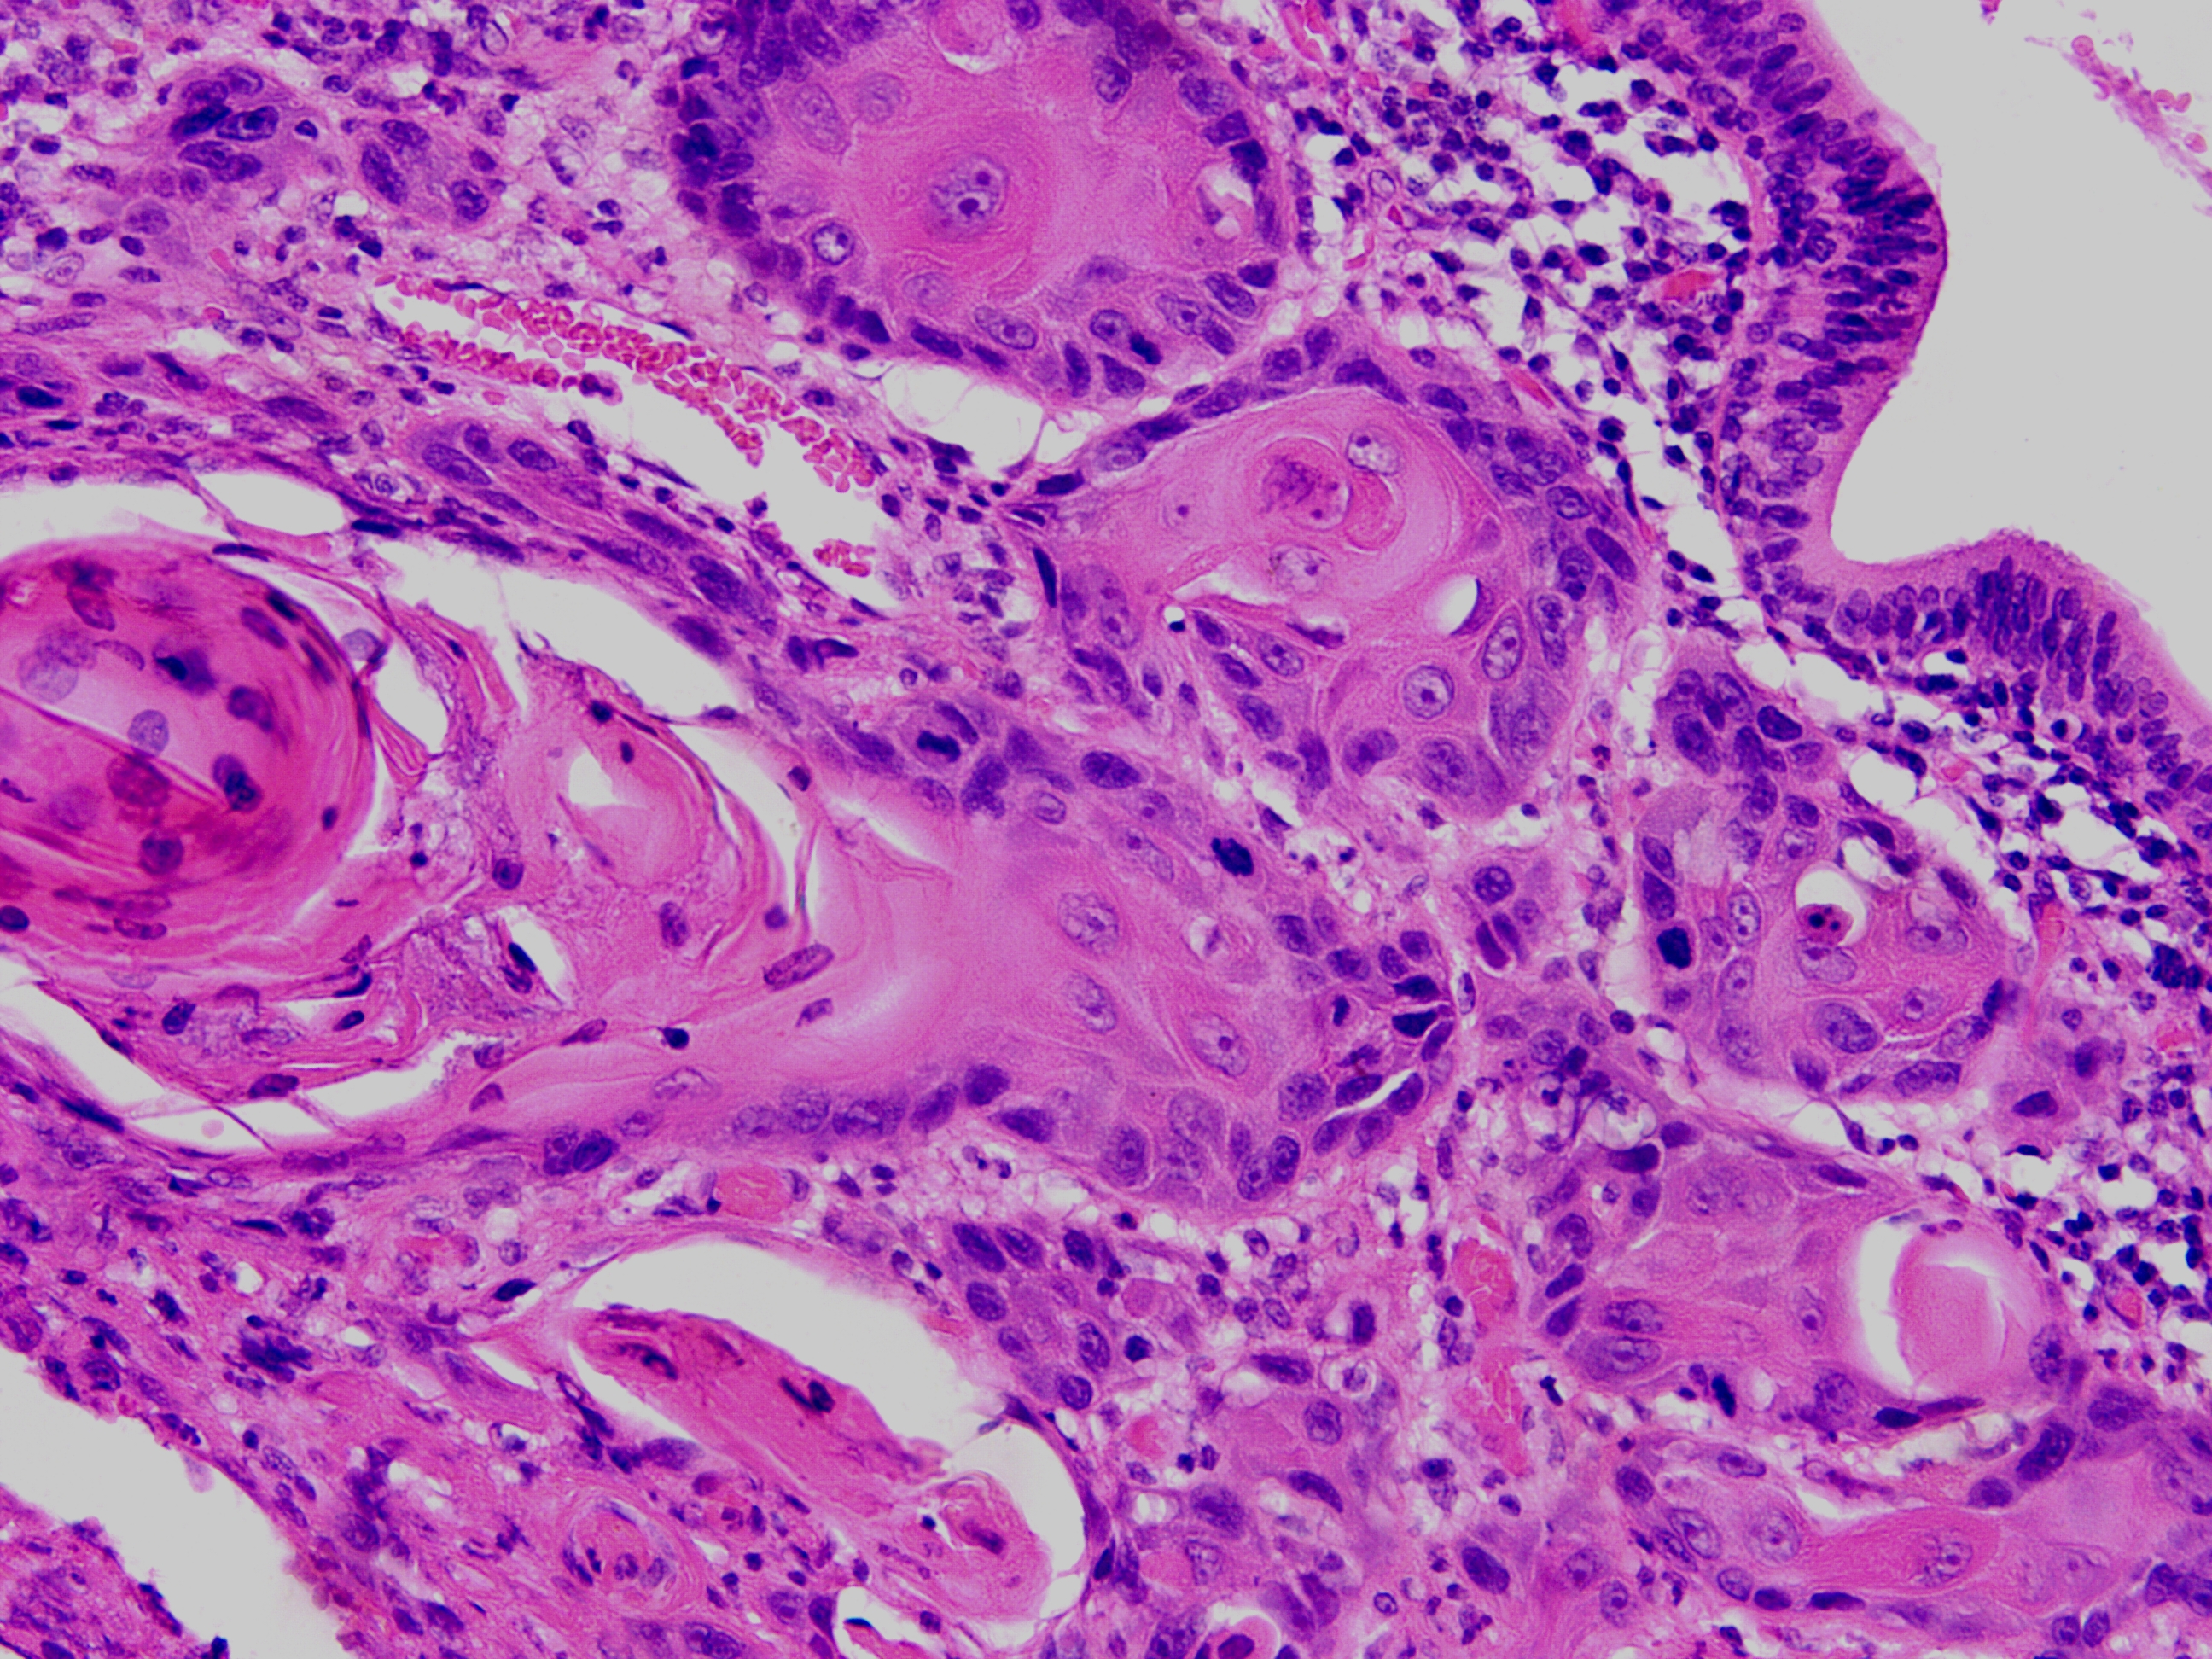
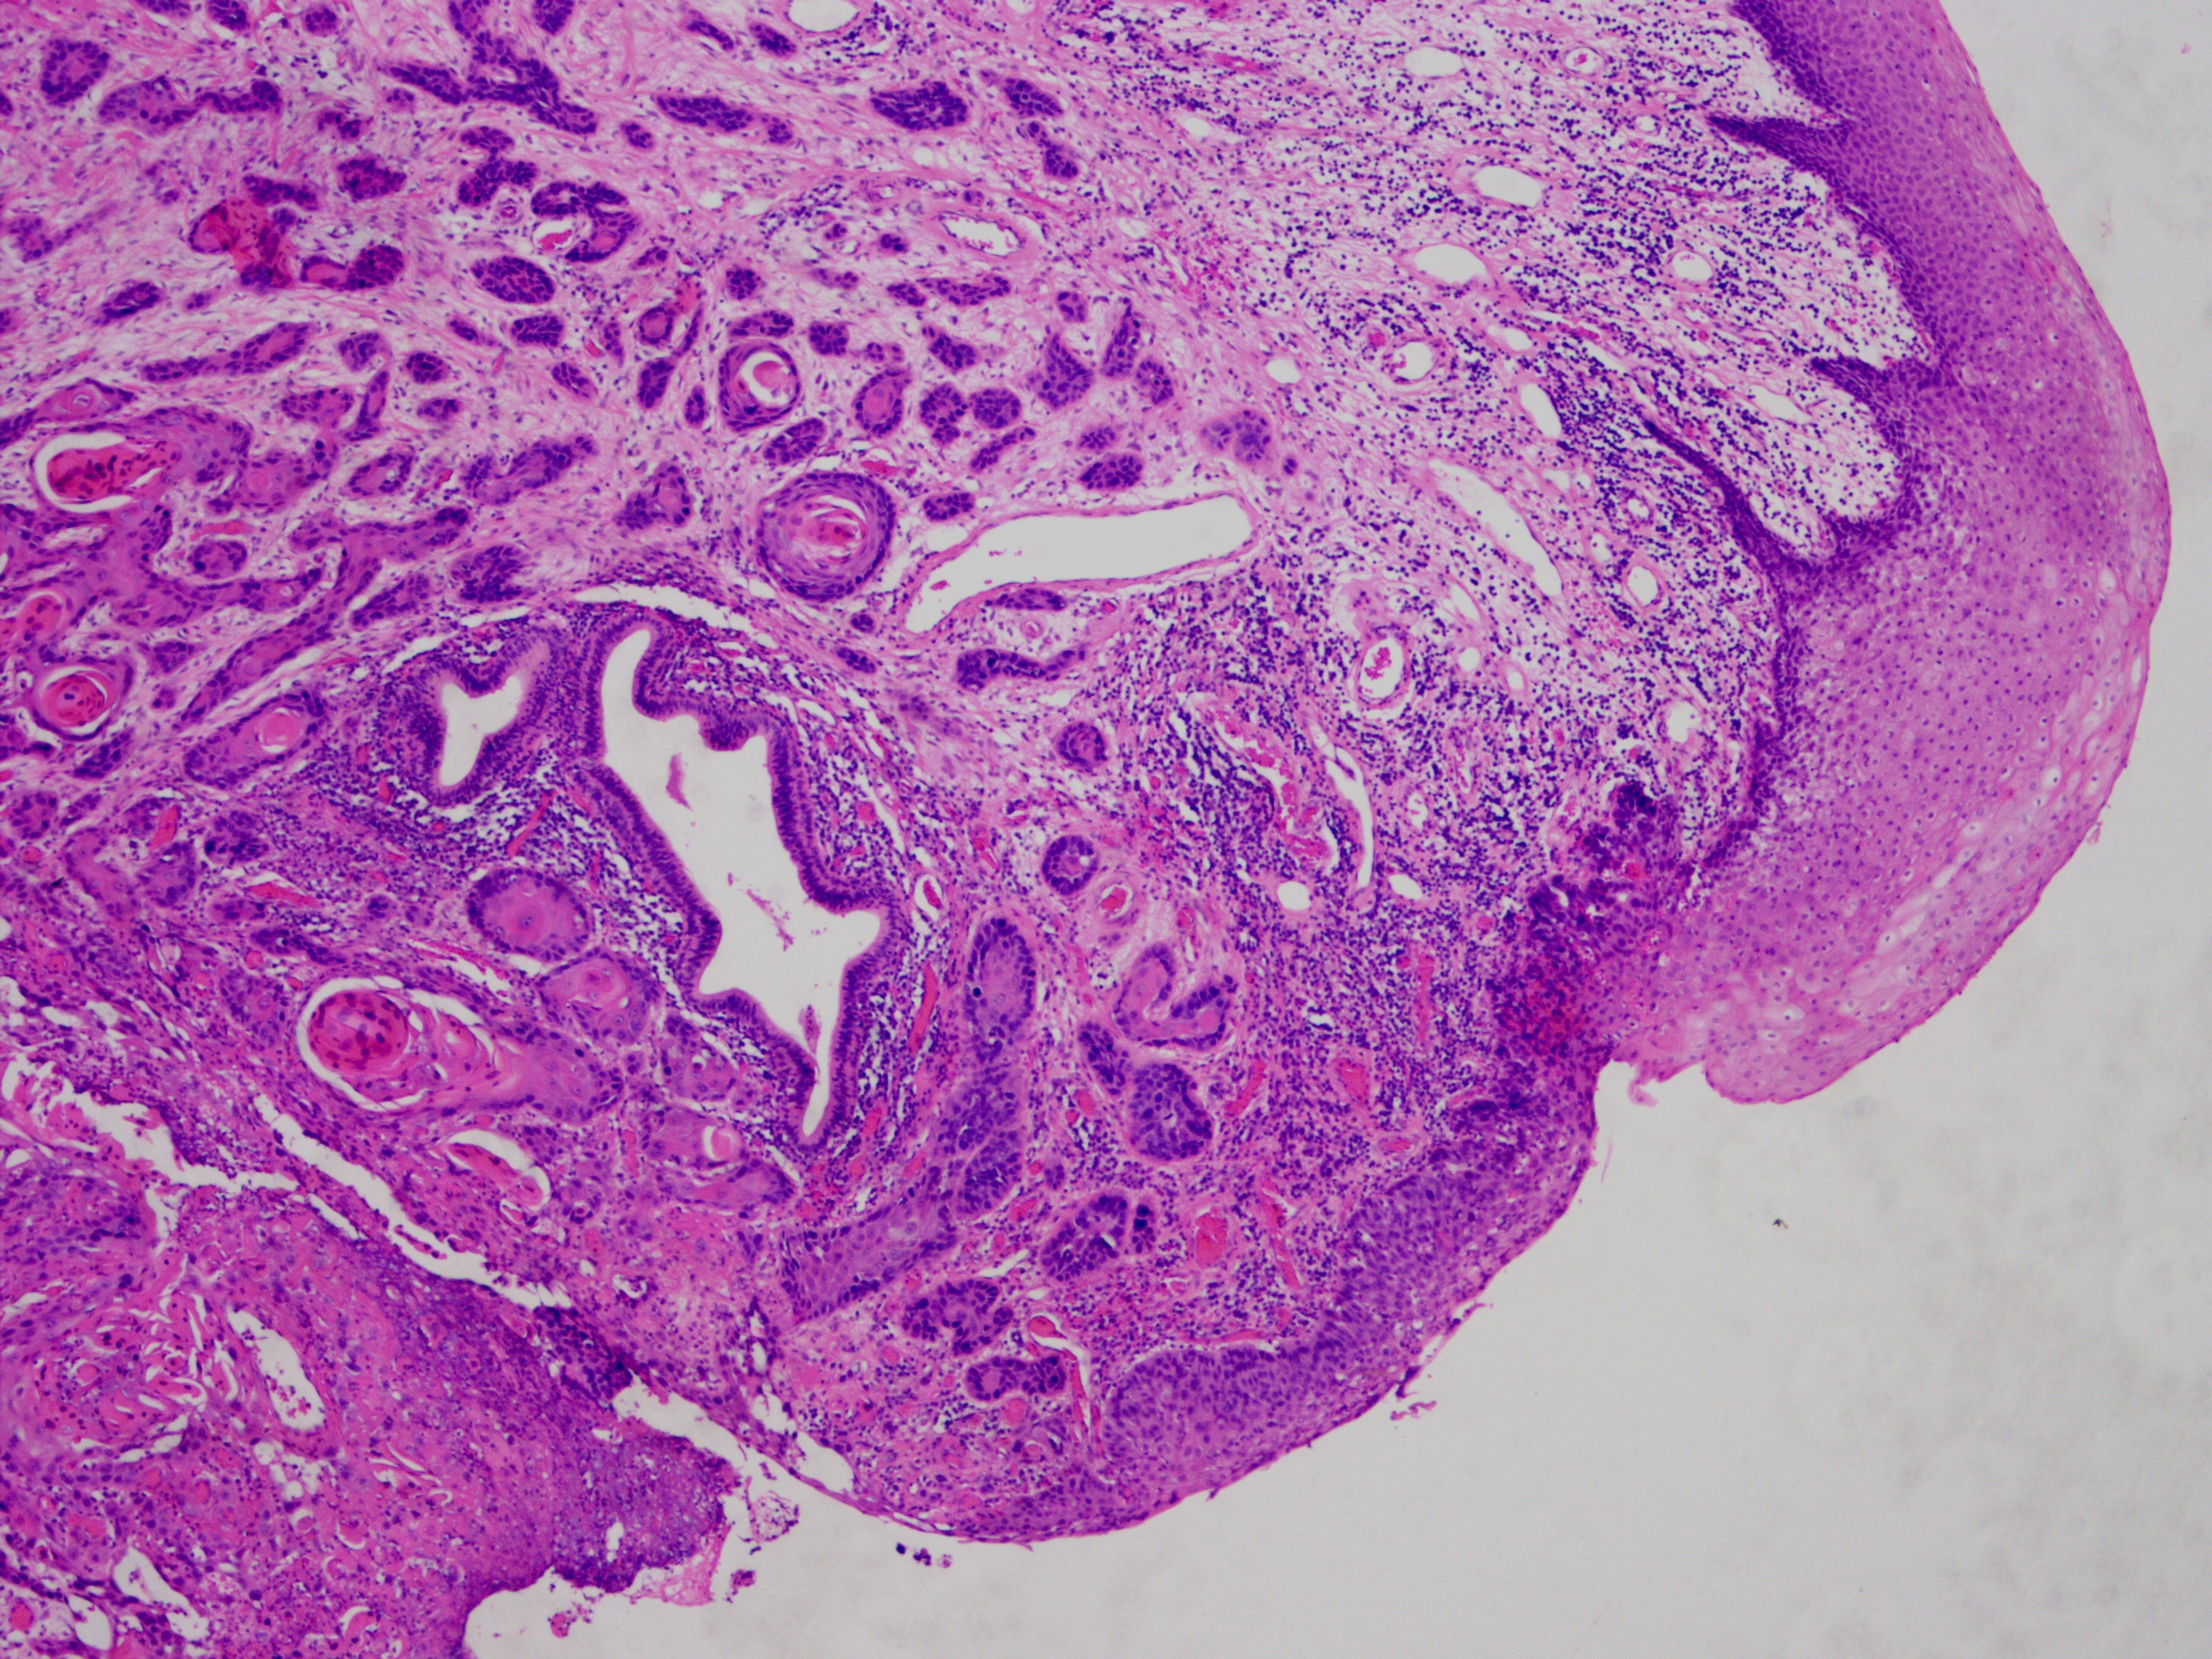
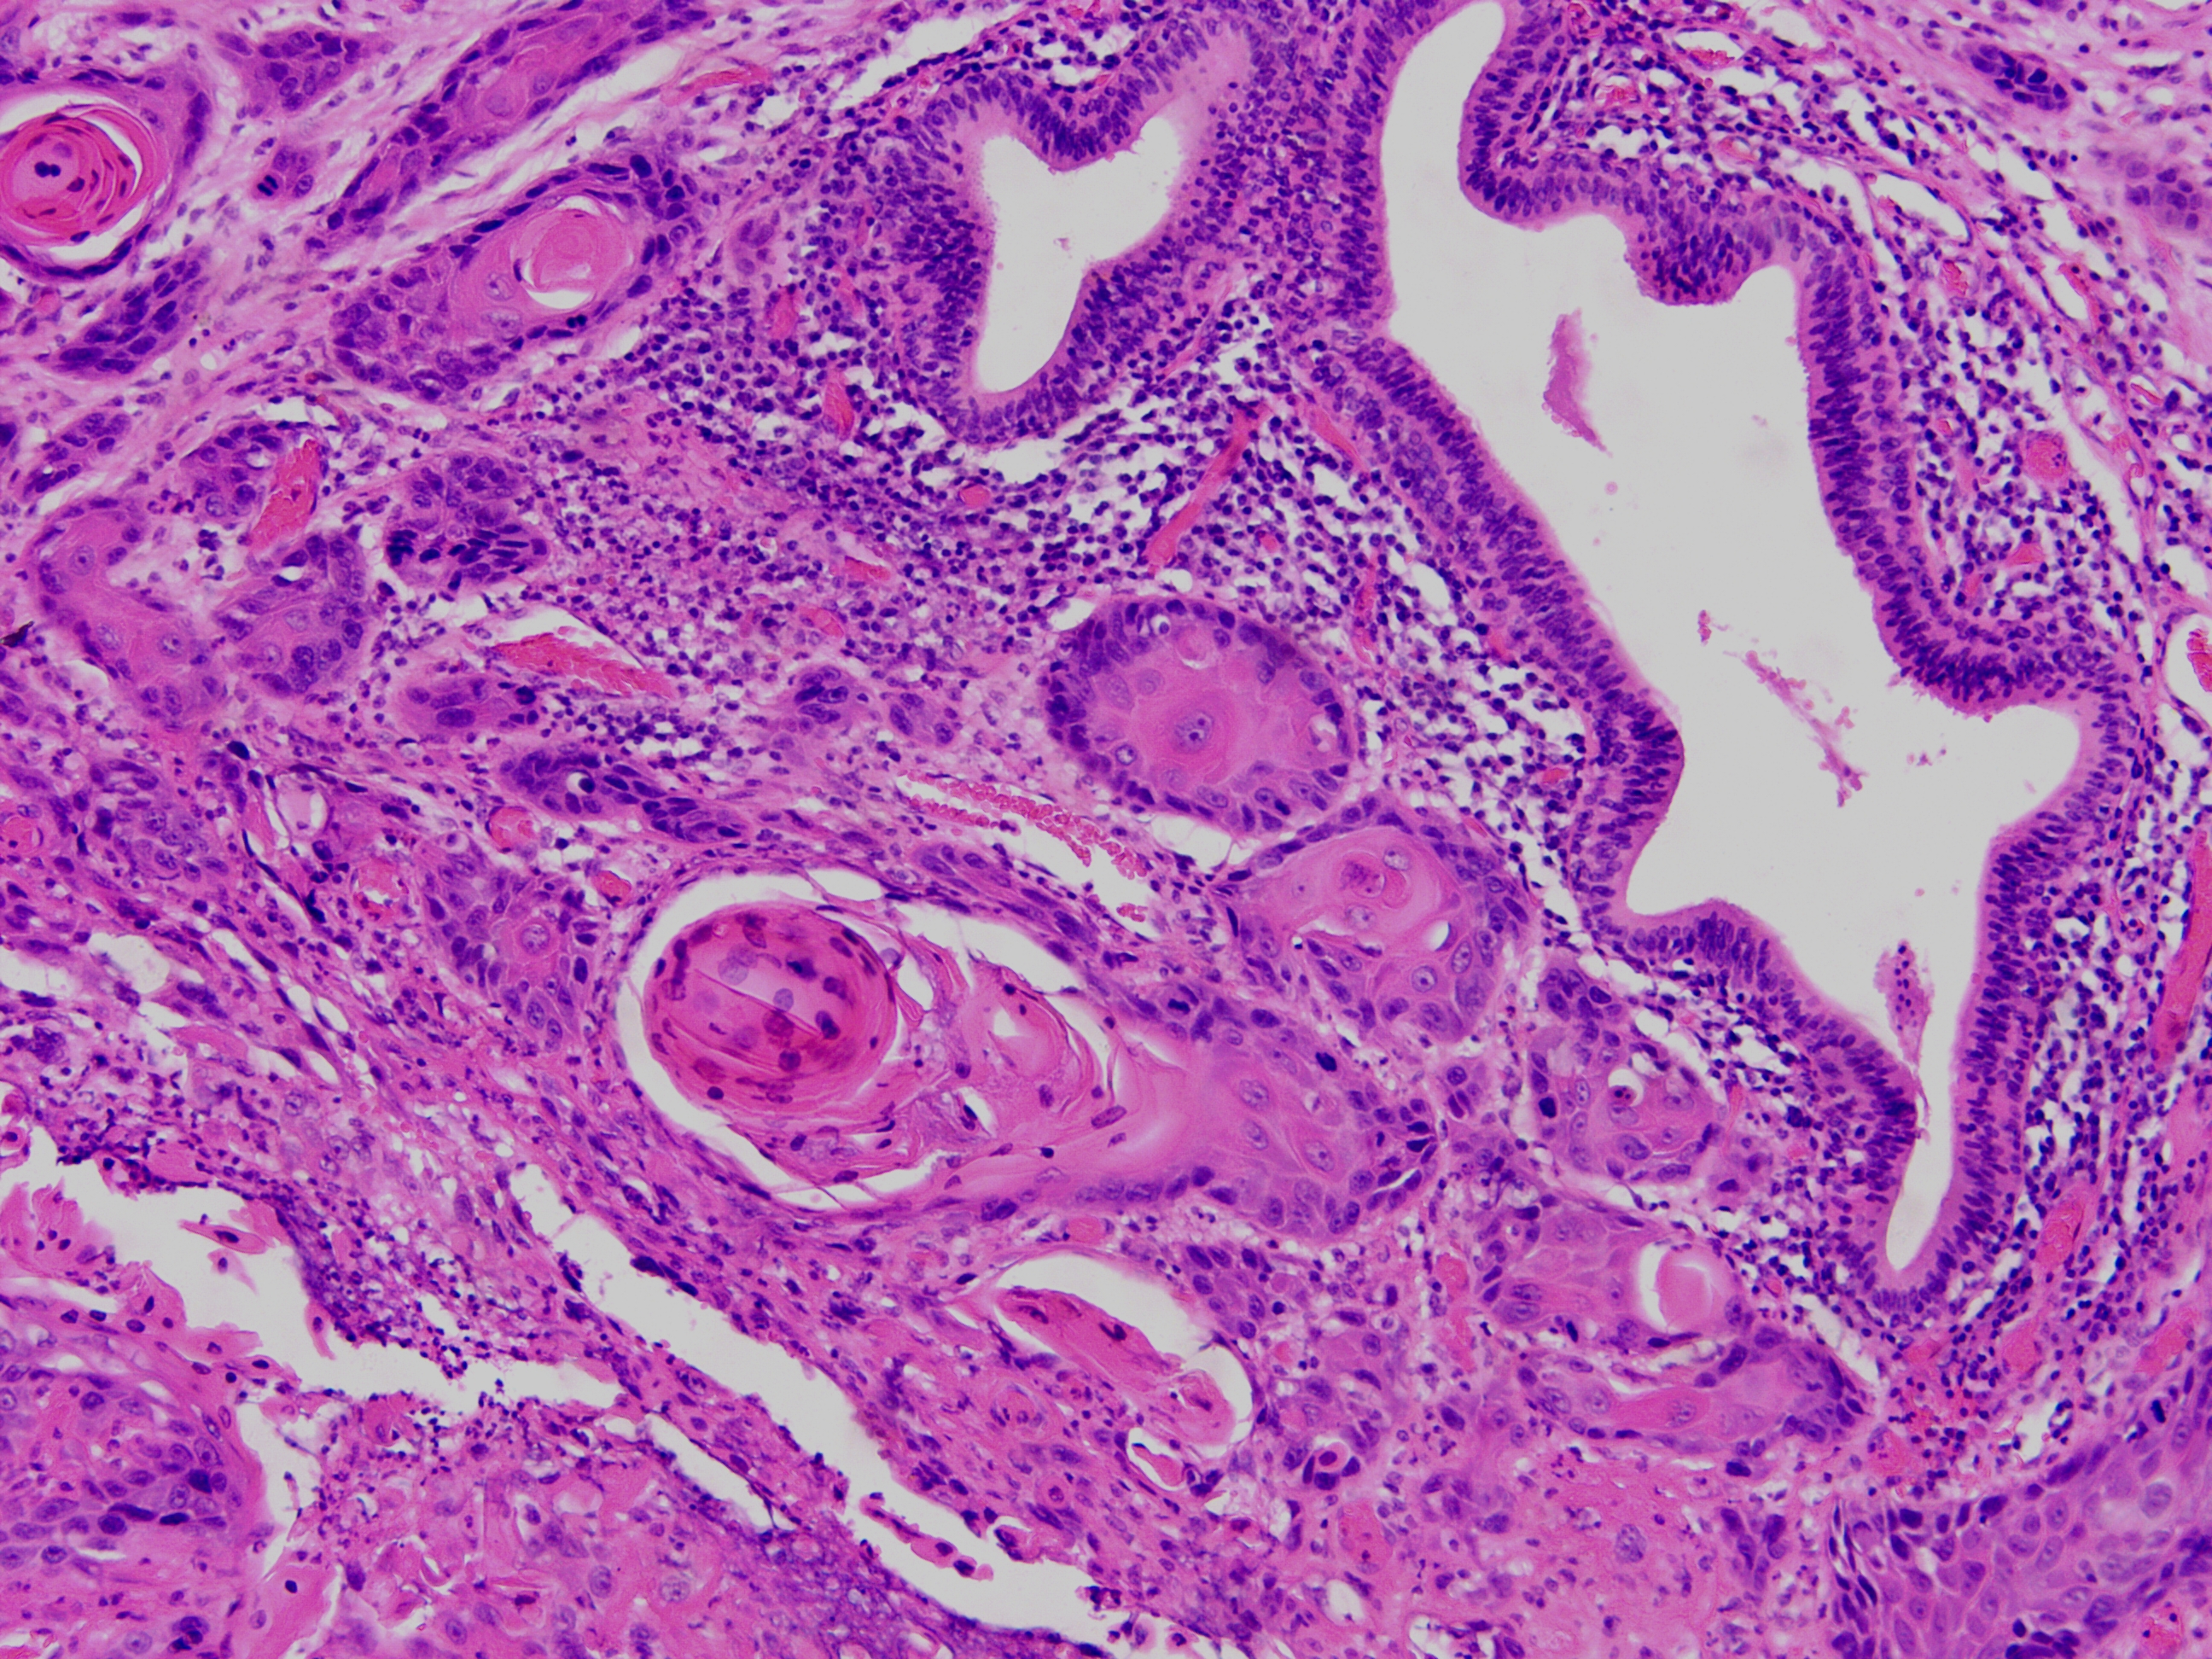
Hematoxylin and eosin section from the floor of the mouth, with the lesion photographed through the microscope at total magnifications of 200×, 40× and 100×, in that order.
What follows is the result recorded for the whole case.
{"diagnosis": "squamous cell carcinoma", "differentiation": "moderately differentiated"}